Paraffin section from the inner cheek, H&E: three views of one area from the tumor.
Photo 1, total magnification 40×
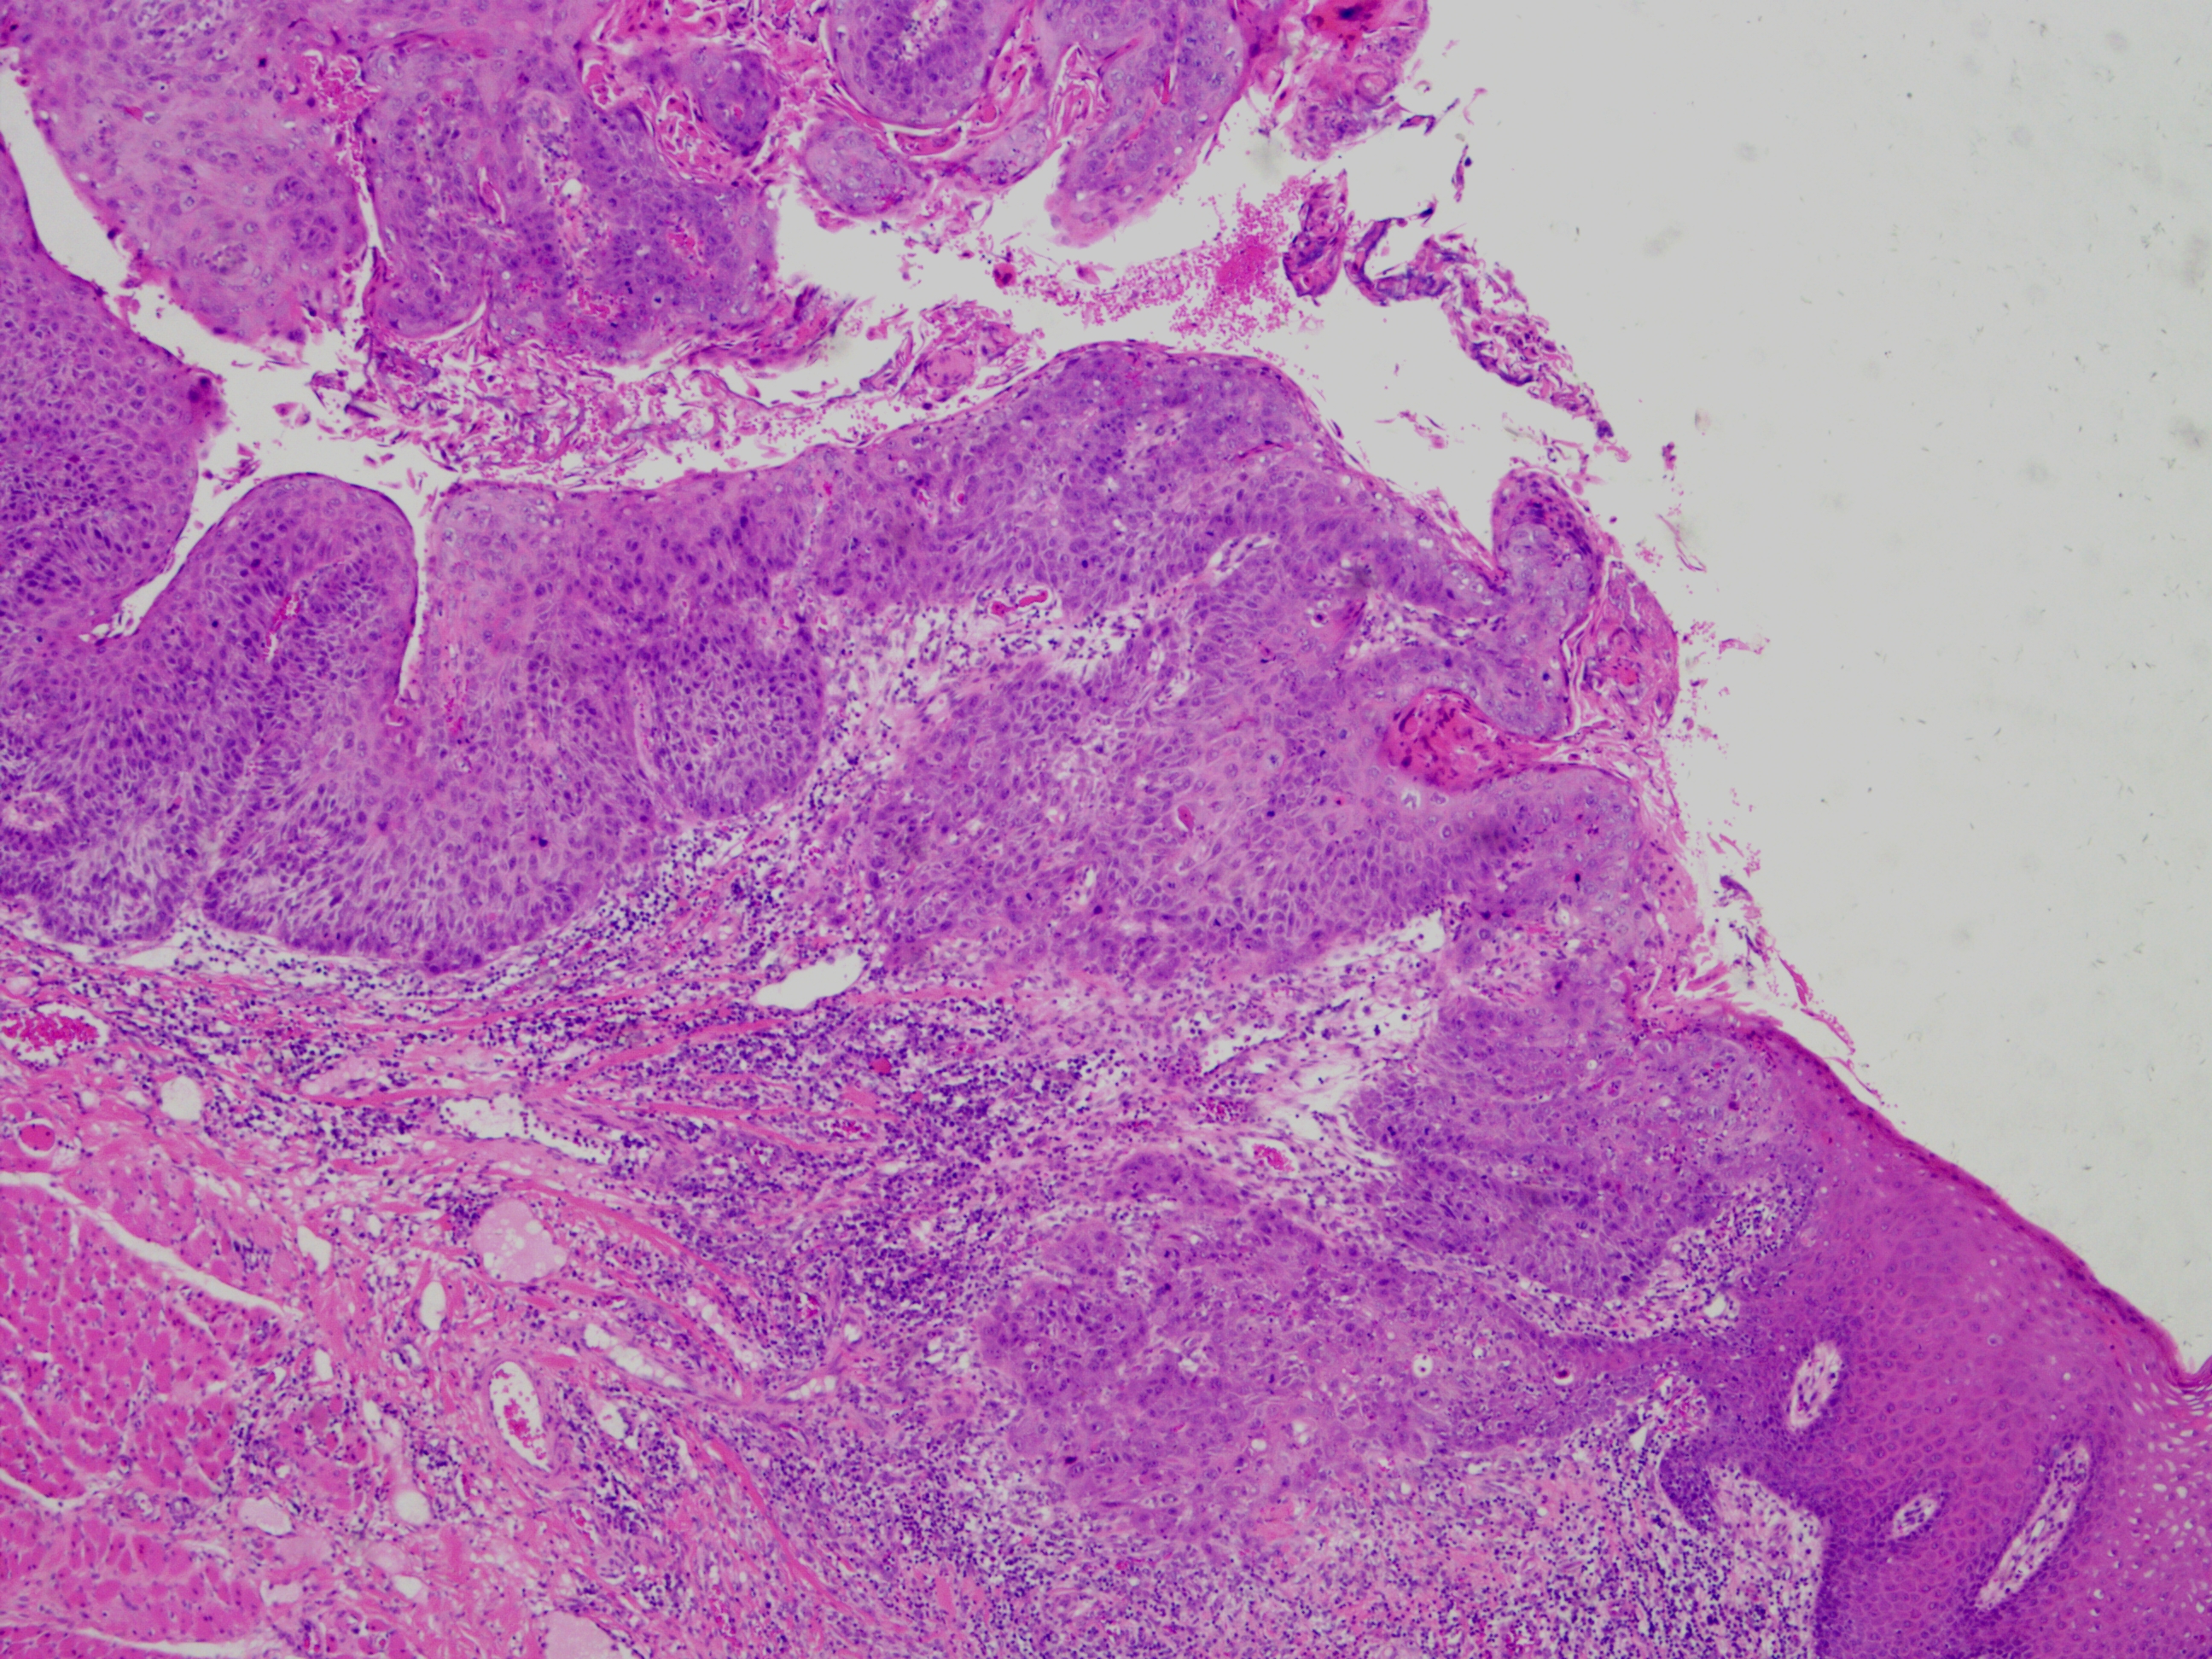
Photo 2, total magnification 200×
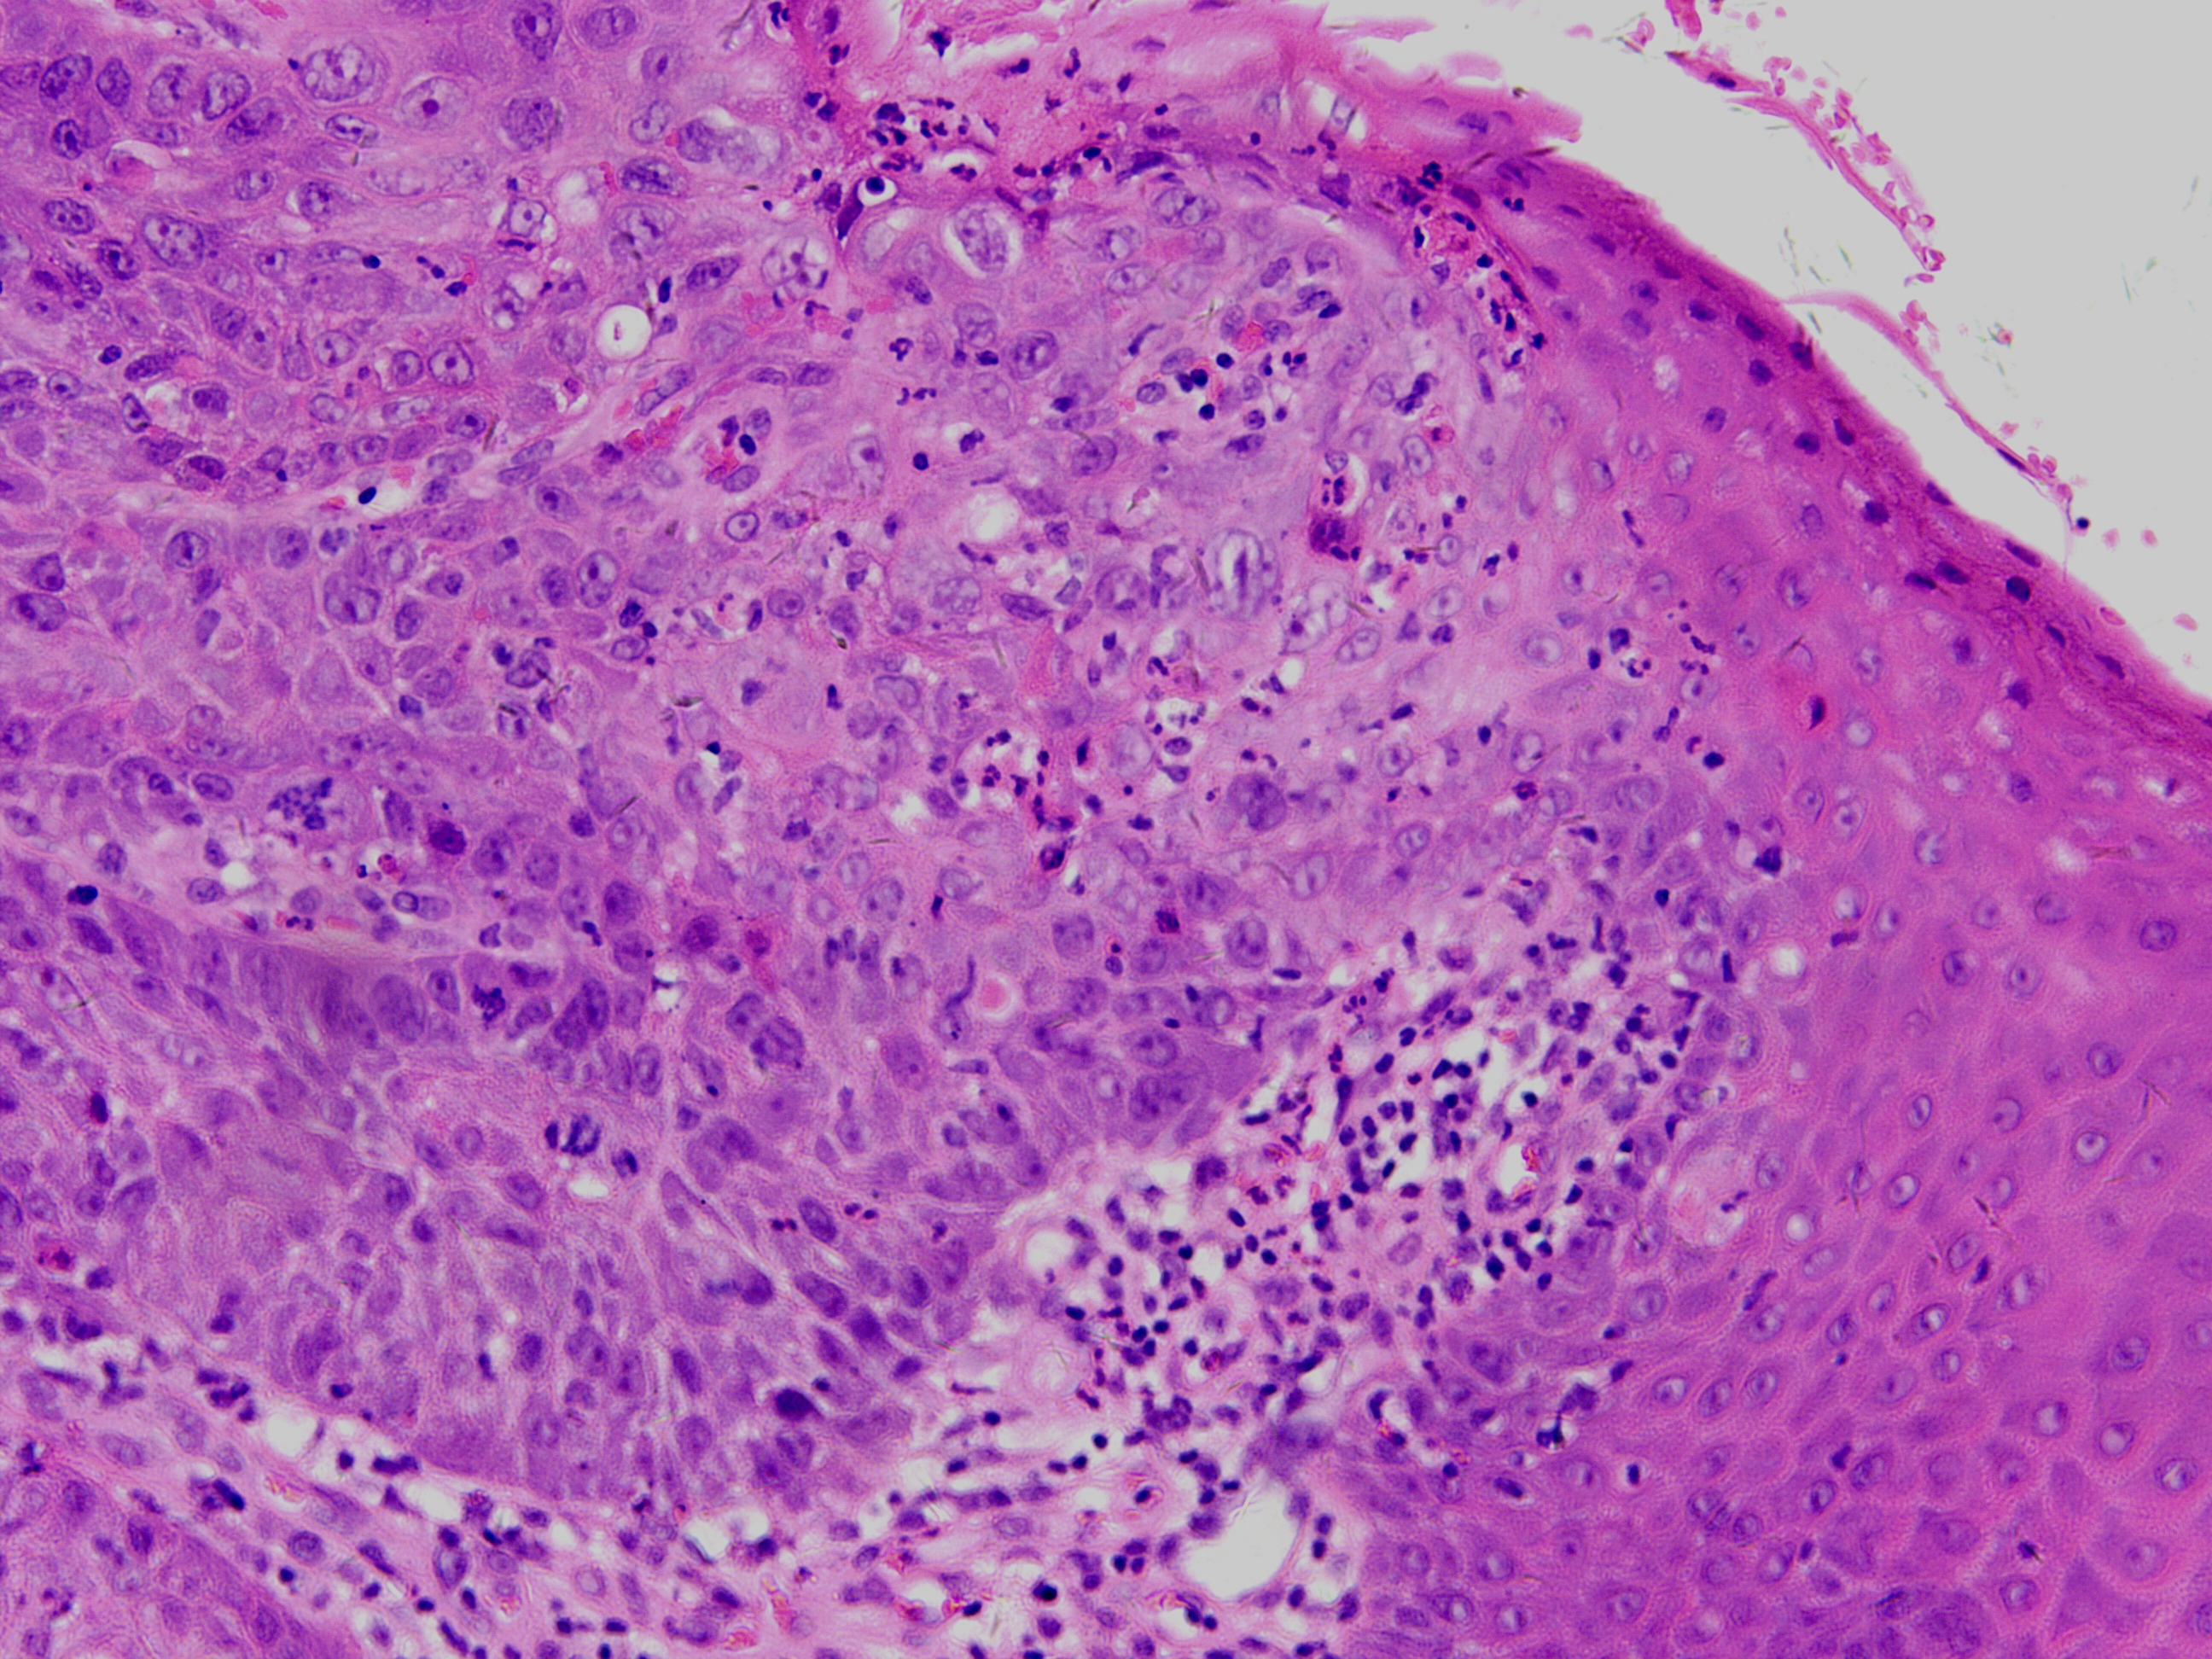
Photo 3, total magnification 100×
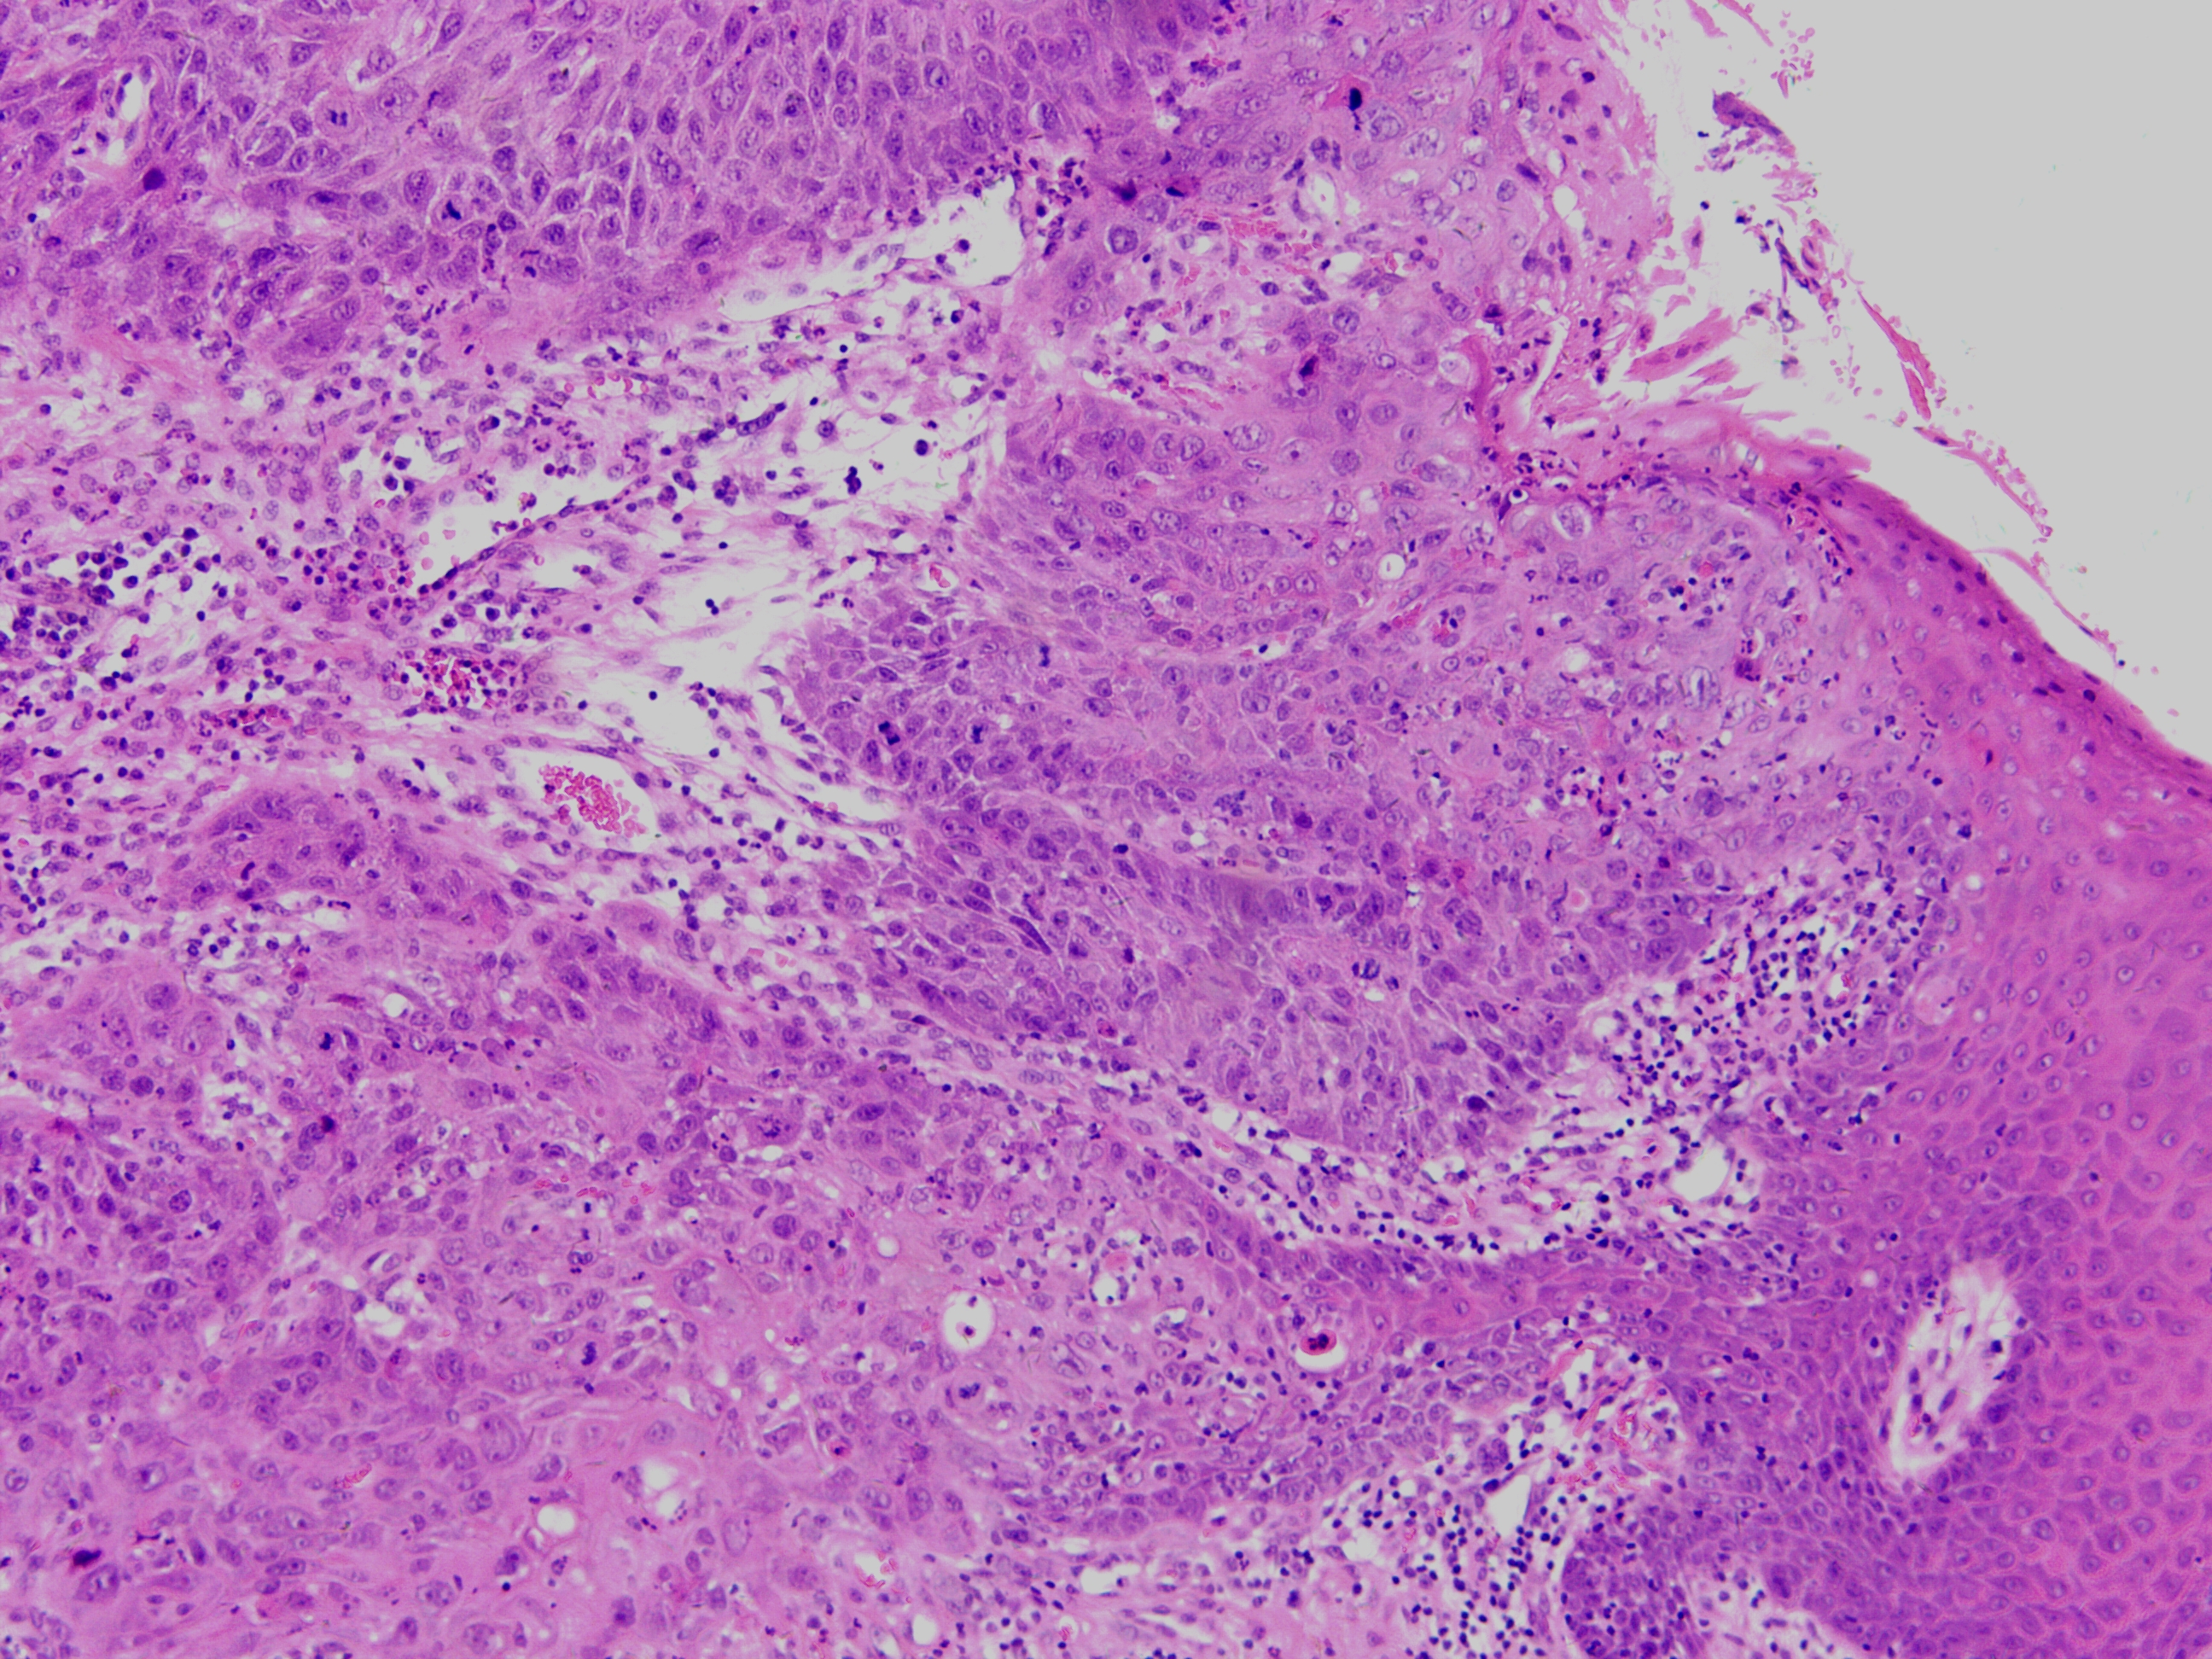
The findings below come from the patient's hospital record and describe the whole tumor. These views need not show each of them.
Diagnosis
Squamous cell carcinoma (SCC), moderately differentiated.
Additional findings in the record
No evidence of intravascular tumor emboli or perineural invasion is recorded. The surgical margin was recorded as clear of tumor.